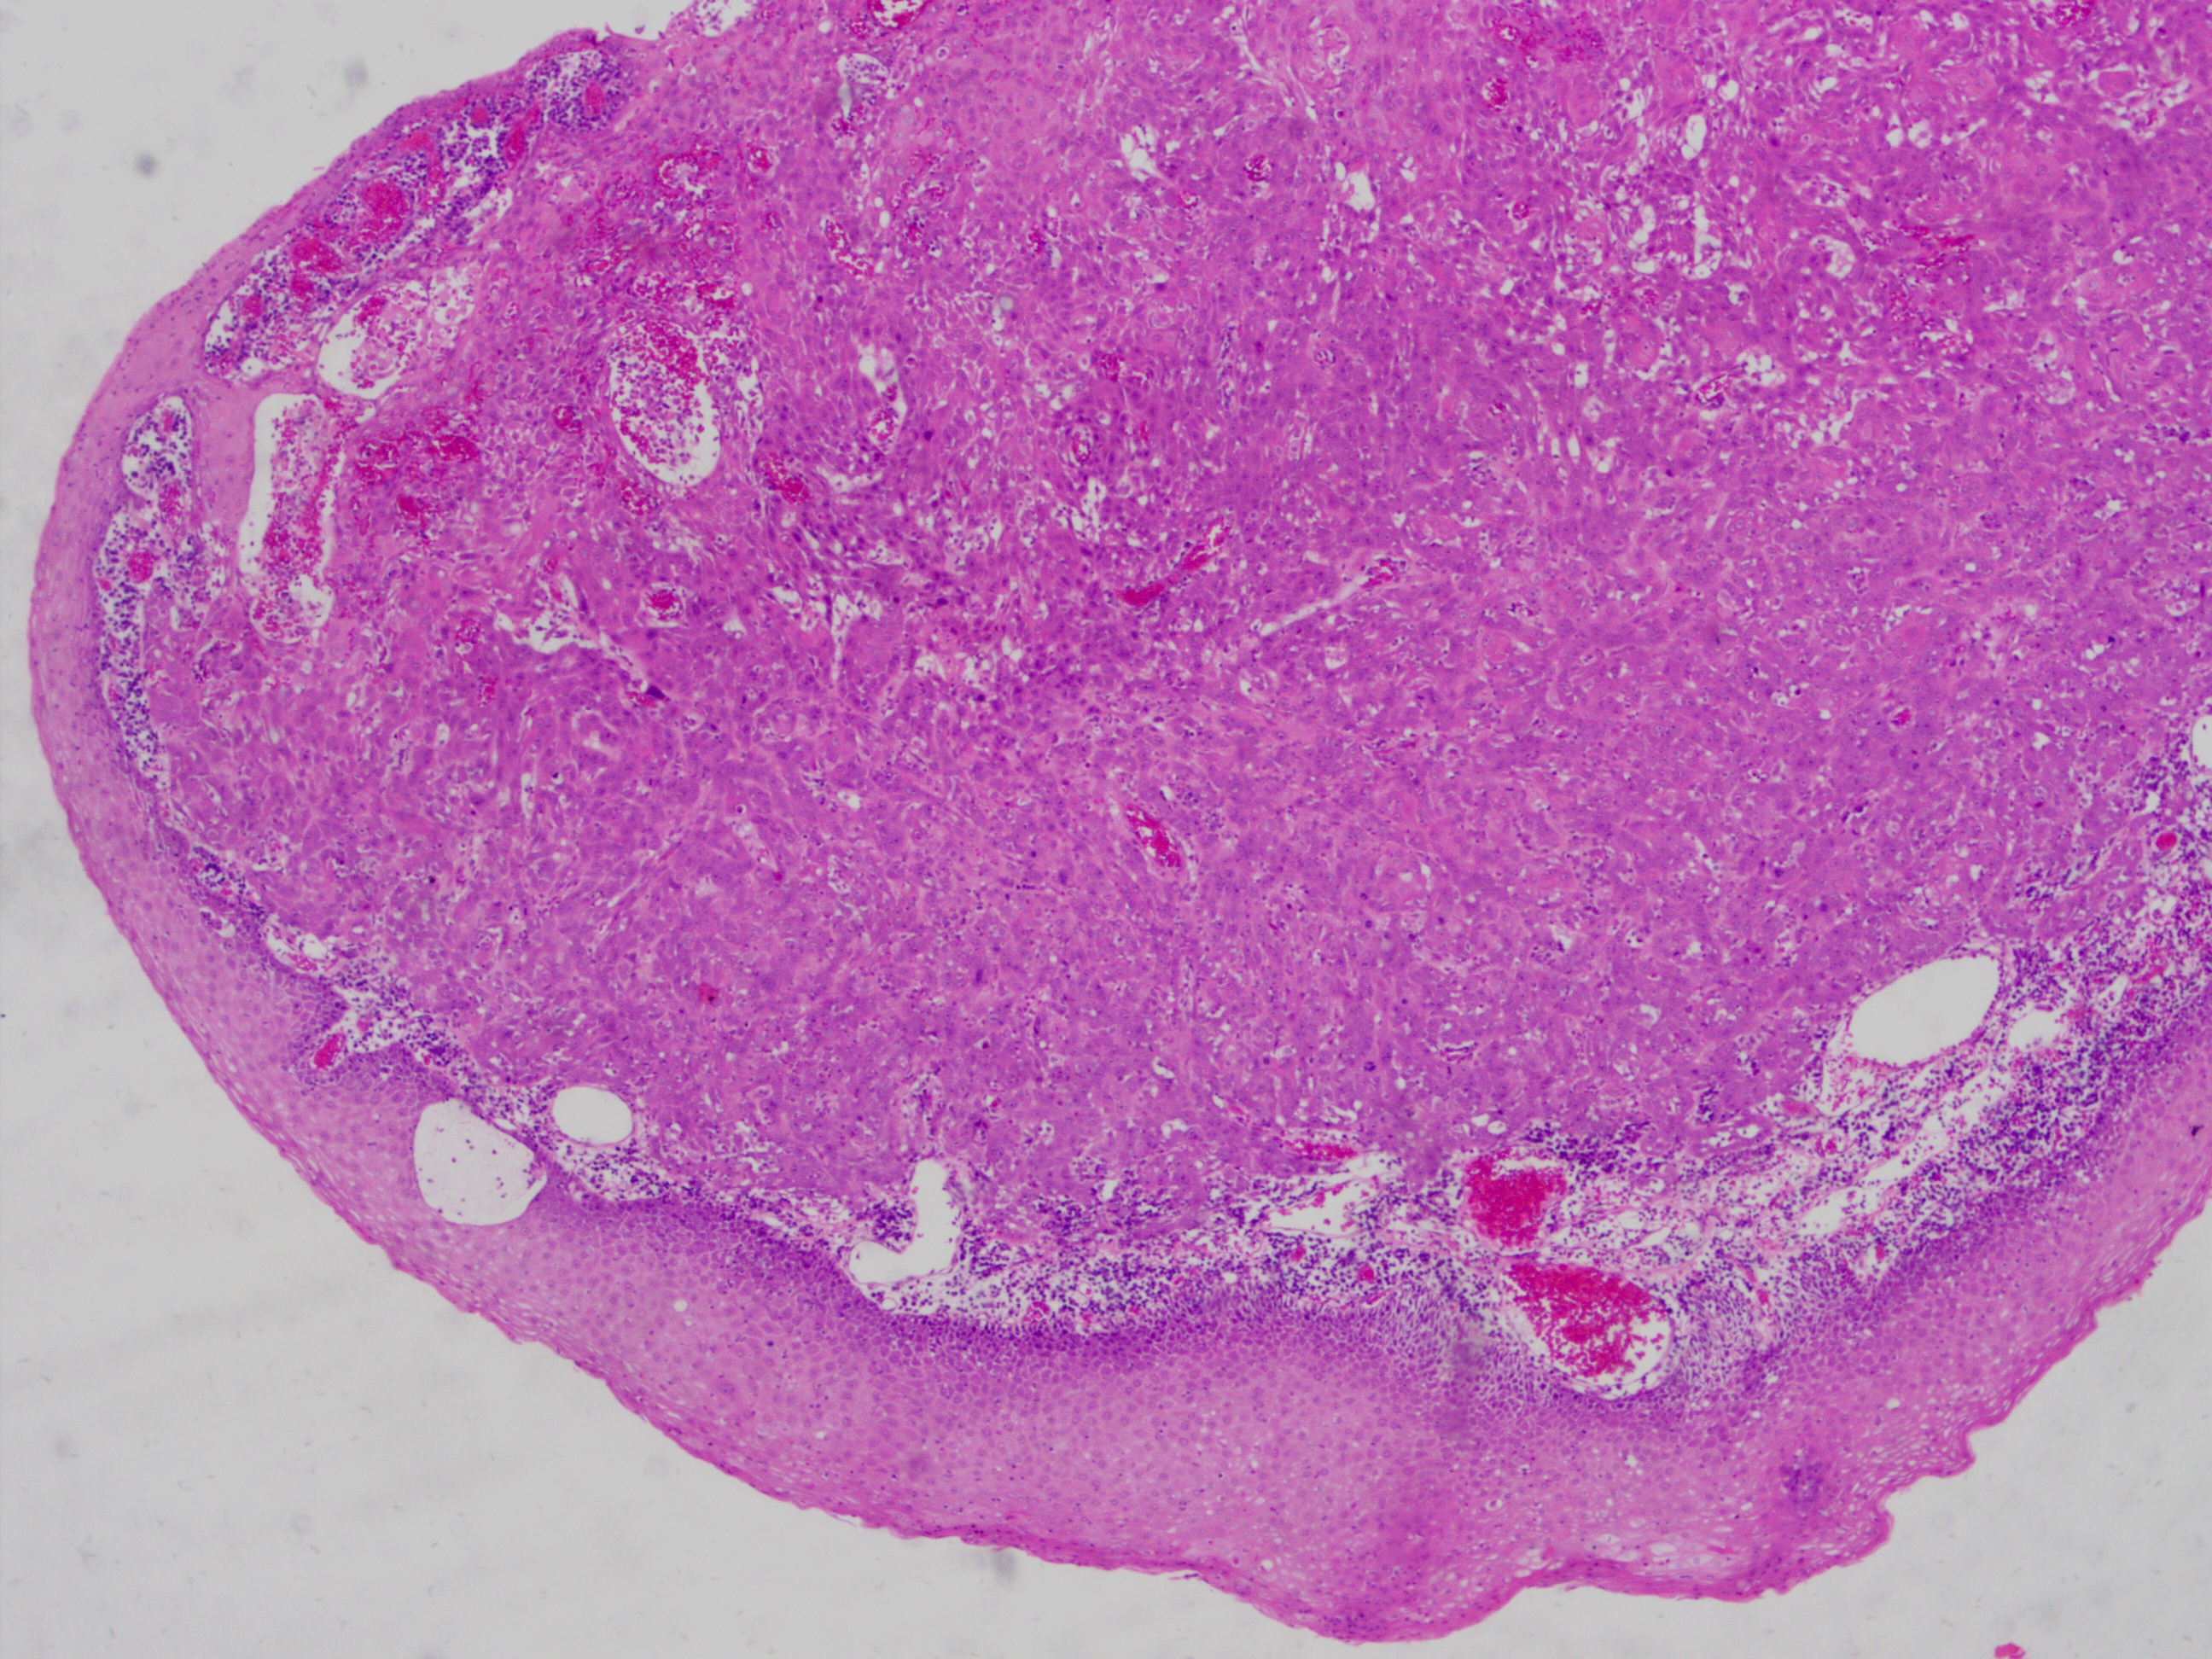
(H&E, original magnification x40)
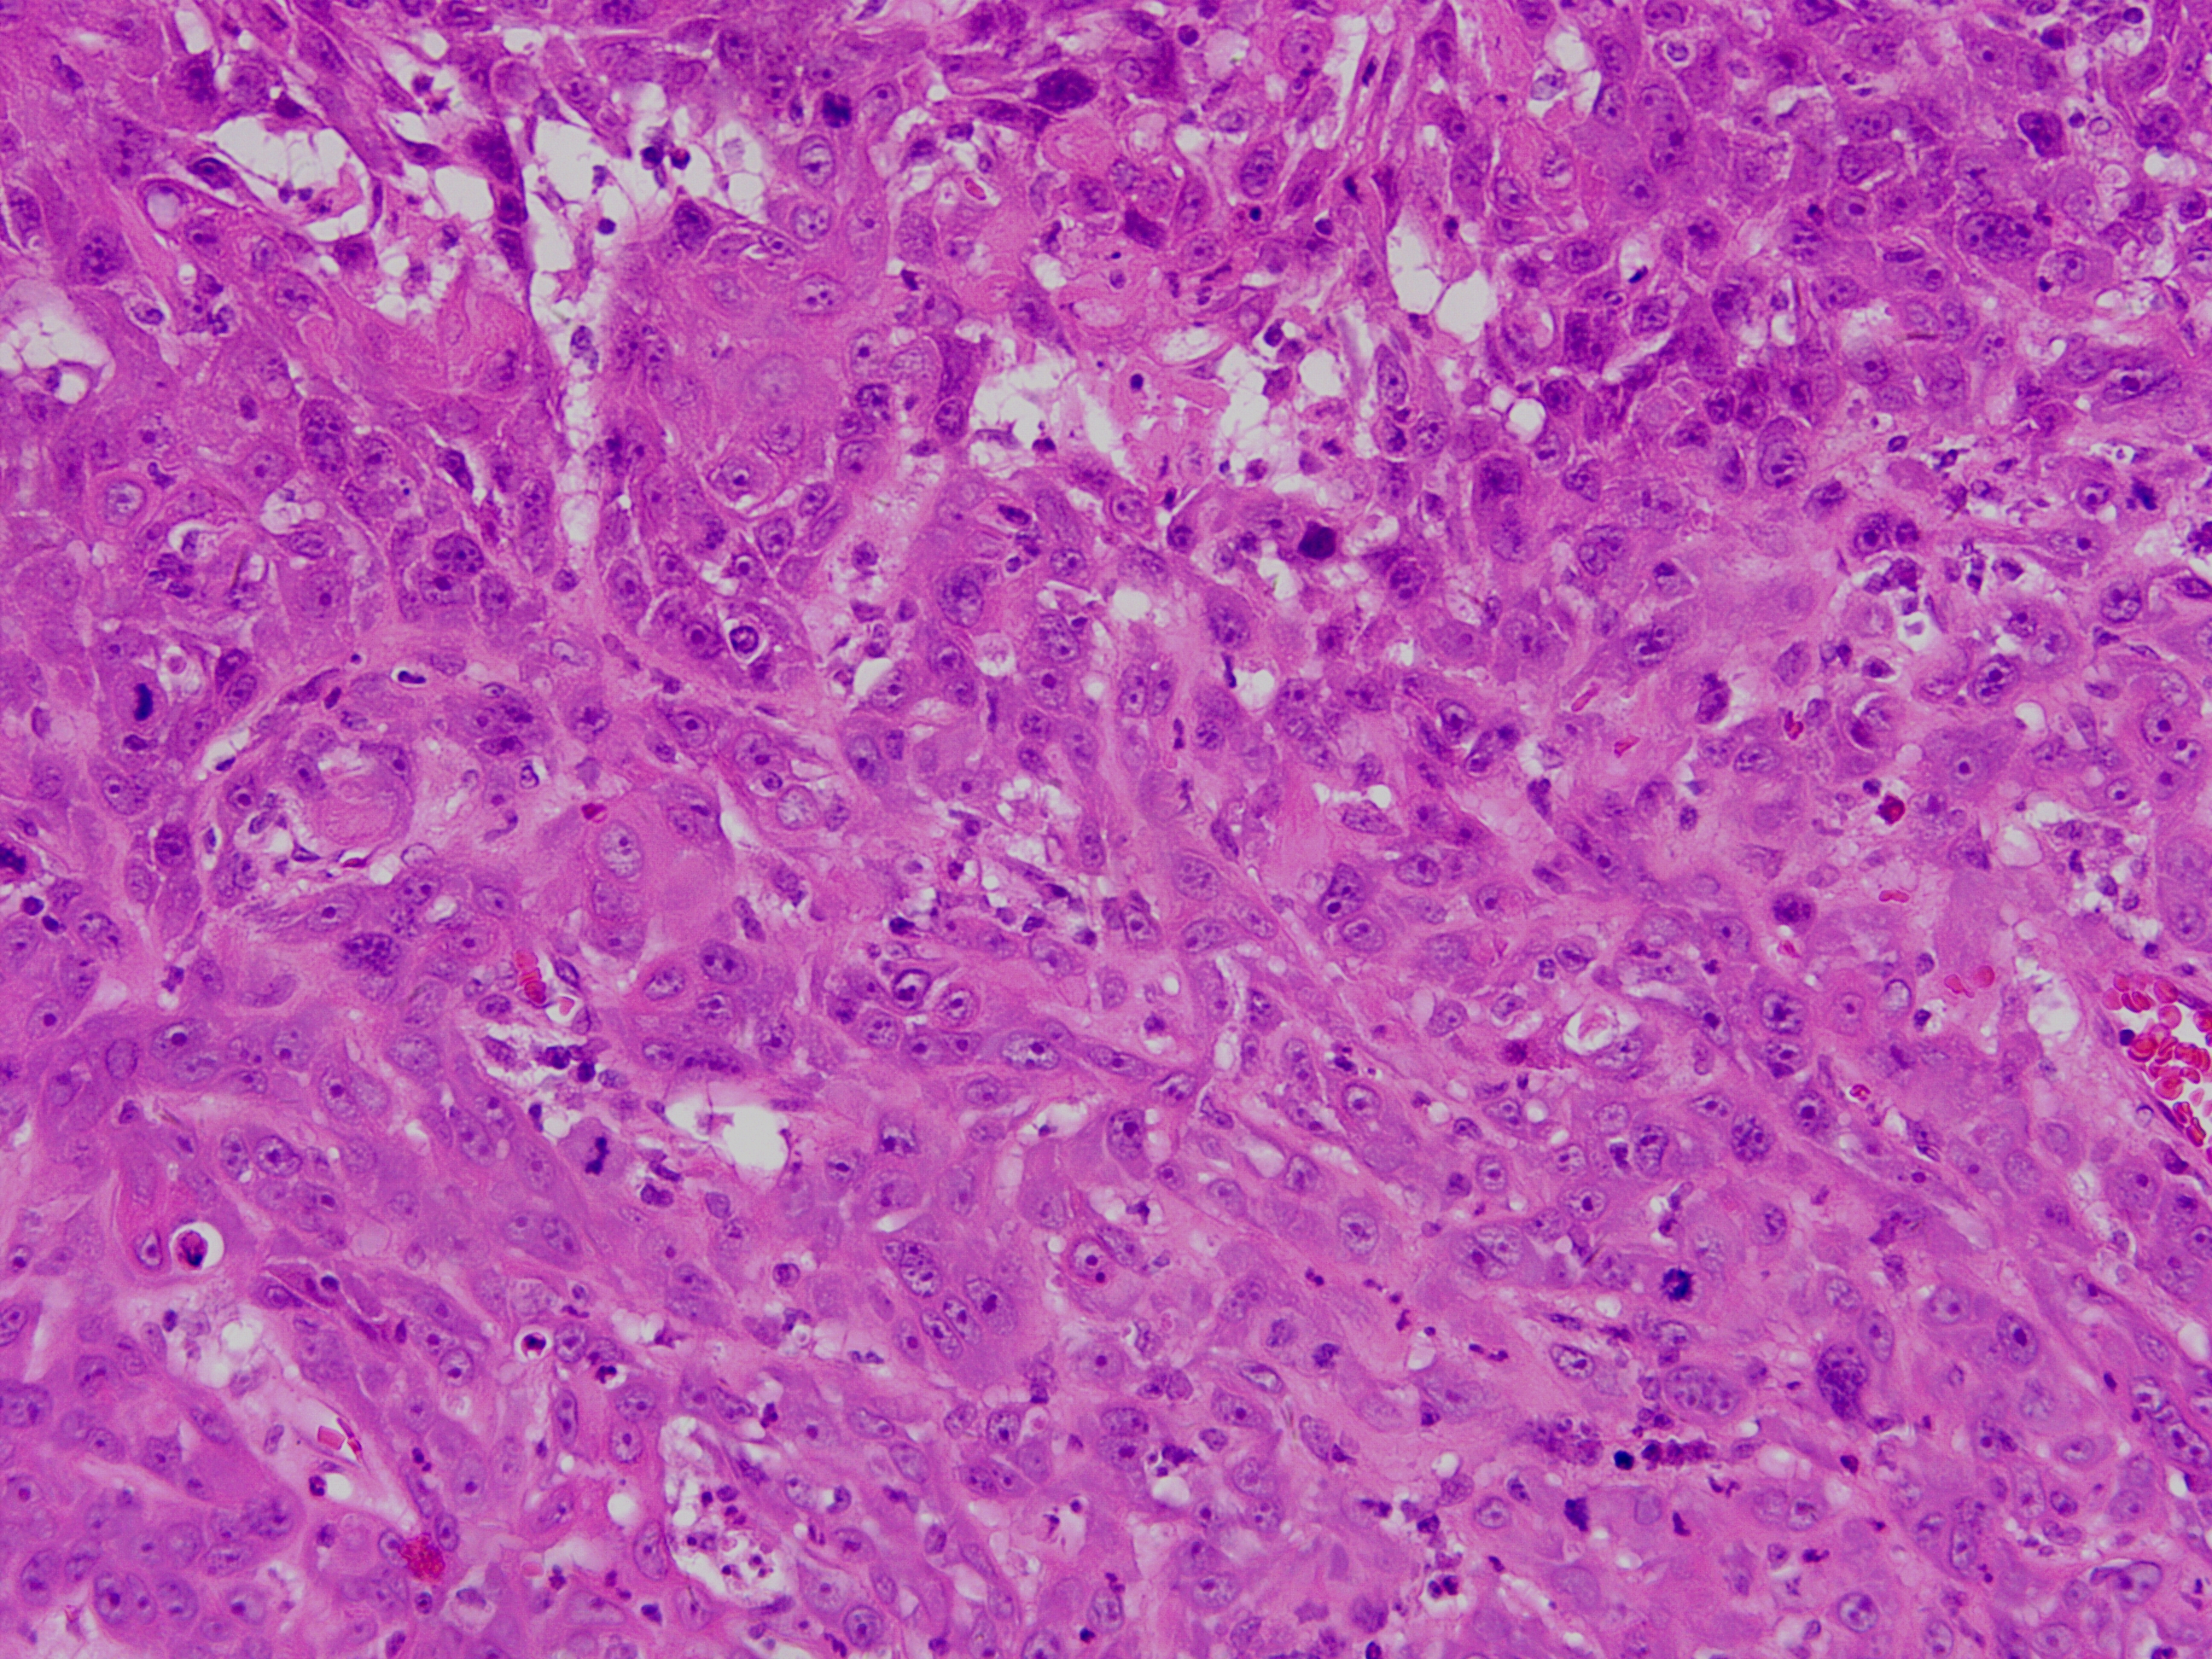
(H&E, original magnification x200)
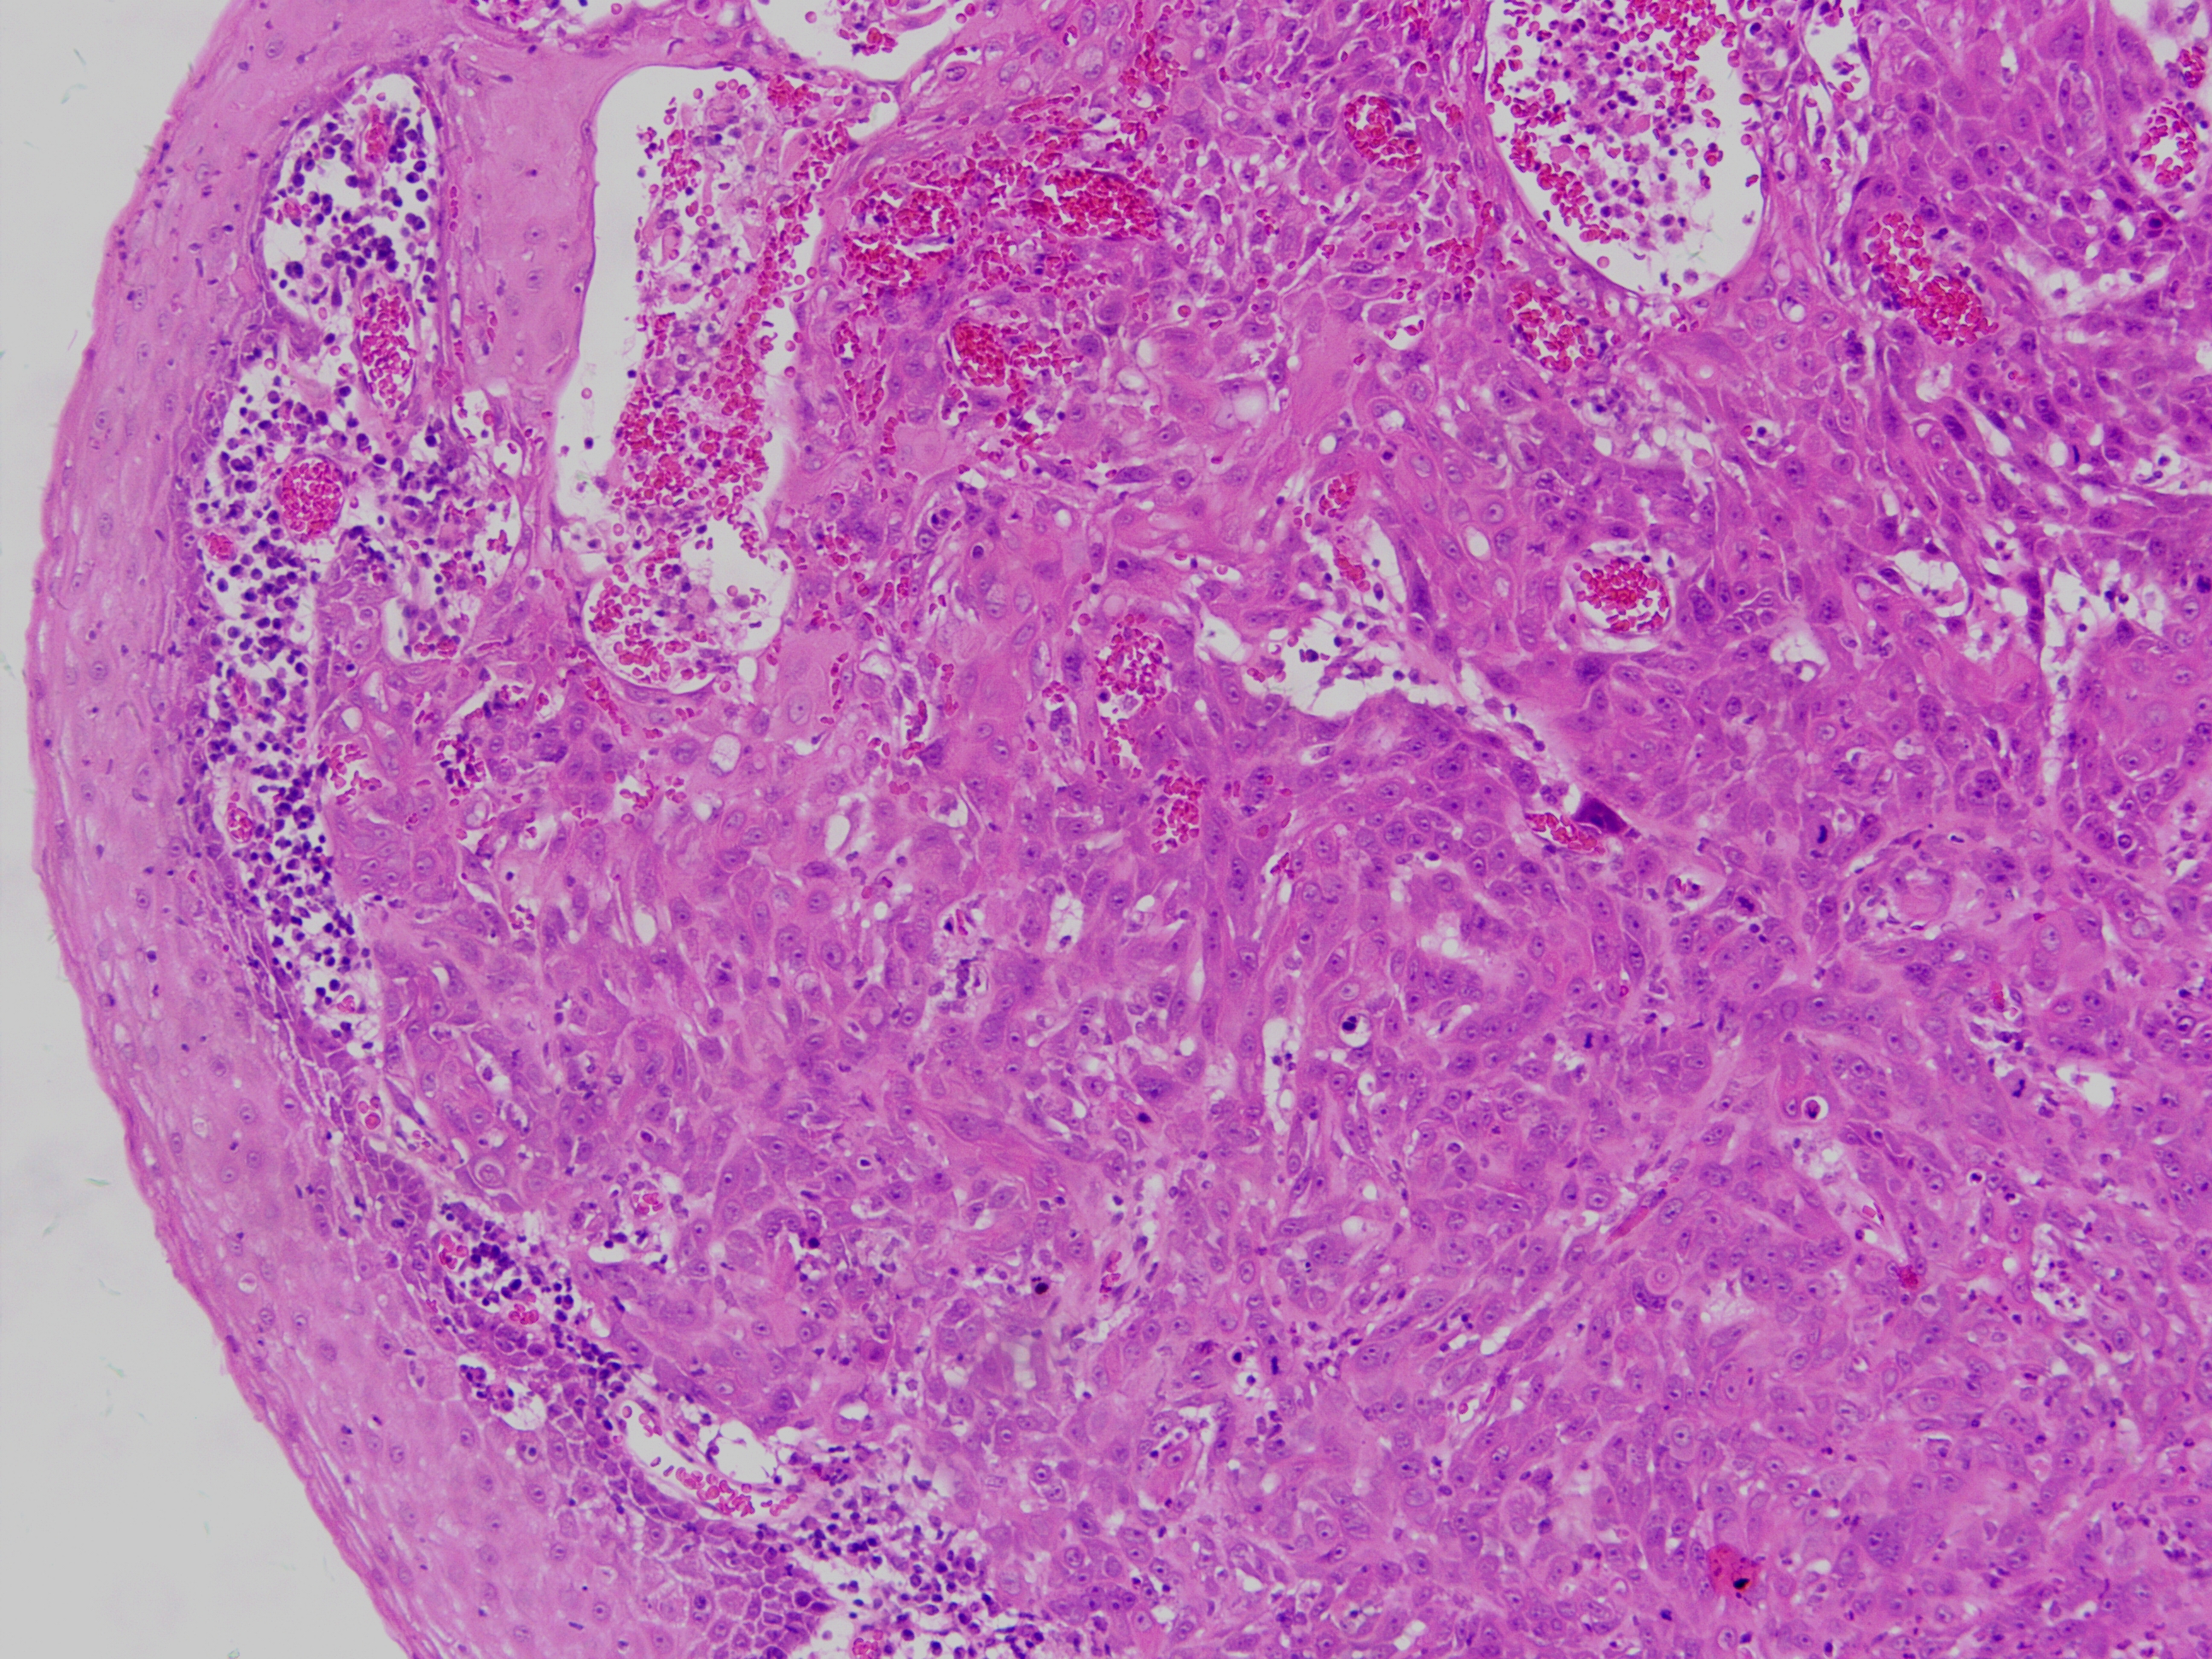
(H&E, original magnification x100)
Light microscopy, hematoxylin and eosin stain, tissue from the tongue. In view is the lesion.
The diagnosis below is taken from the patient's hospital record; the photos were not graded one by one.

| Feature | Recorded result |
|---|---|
| Diagnosis | oral squamous cell carcinoma |
| Tumor differentiation | moderately differentiated |